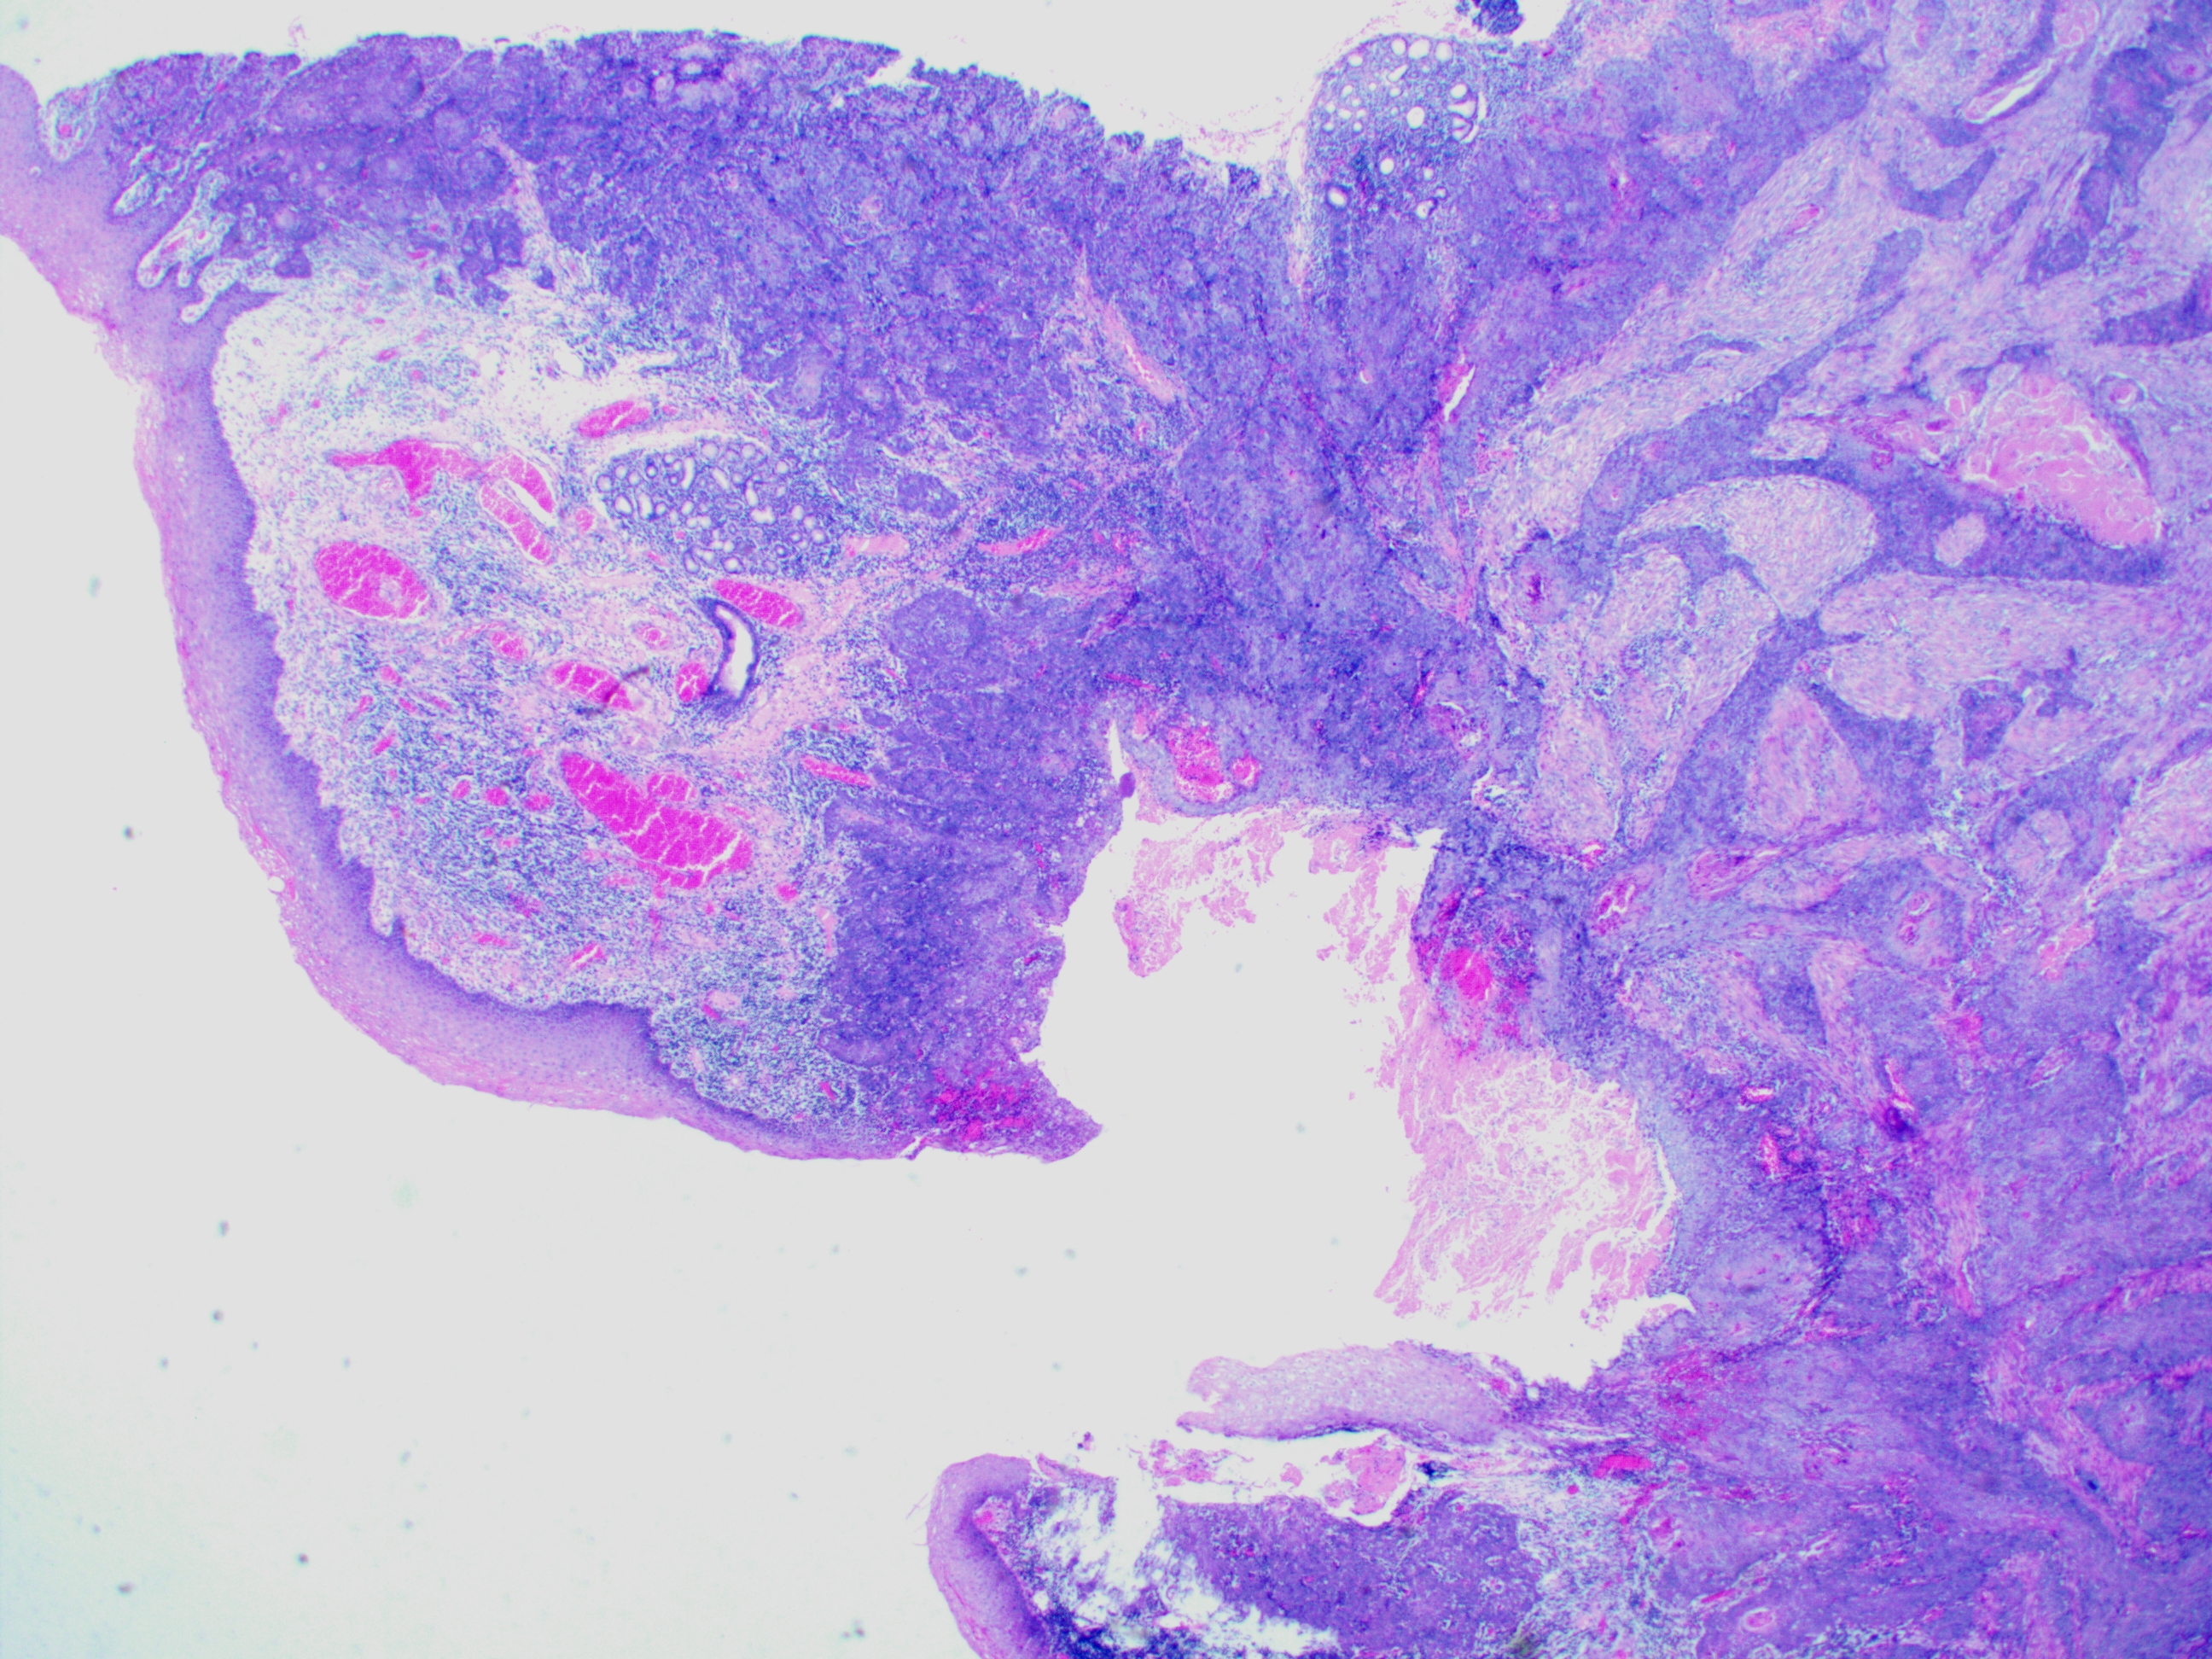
View 1: ×20.
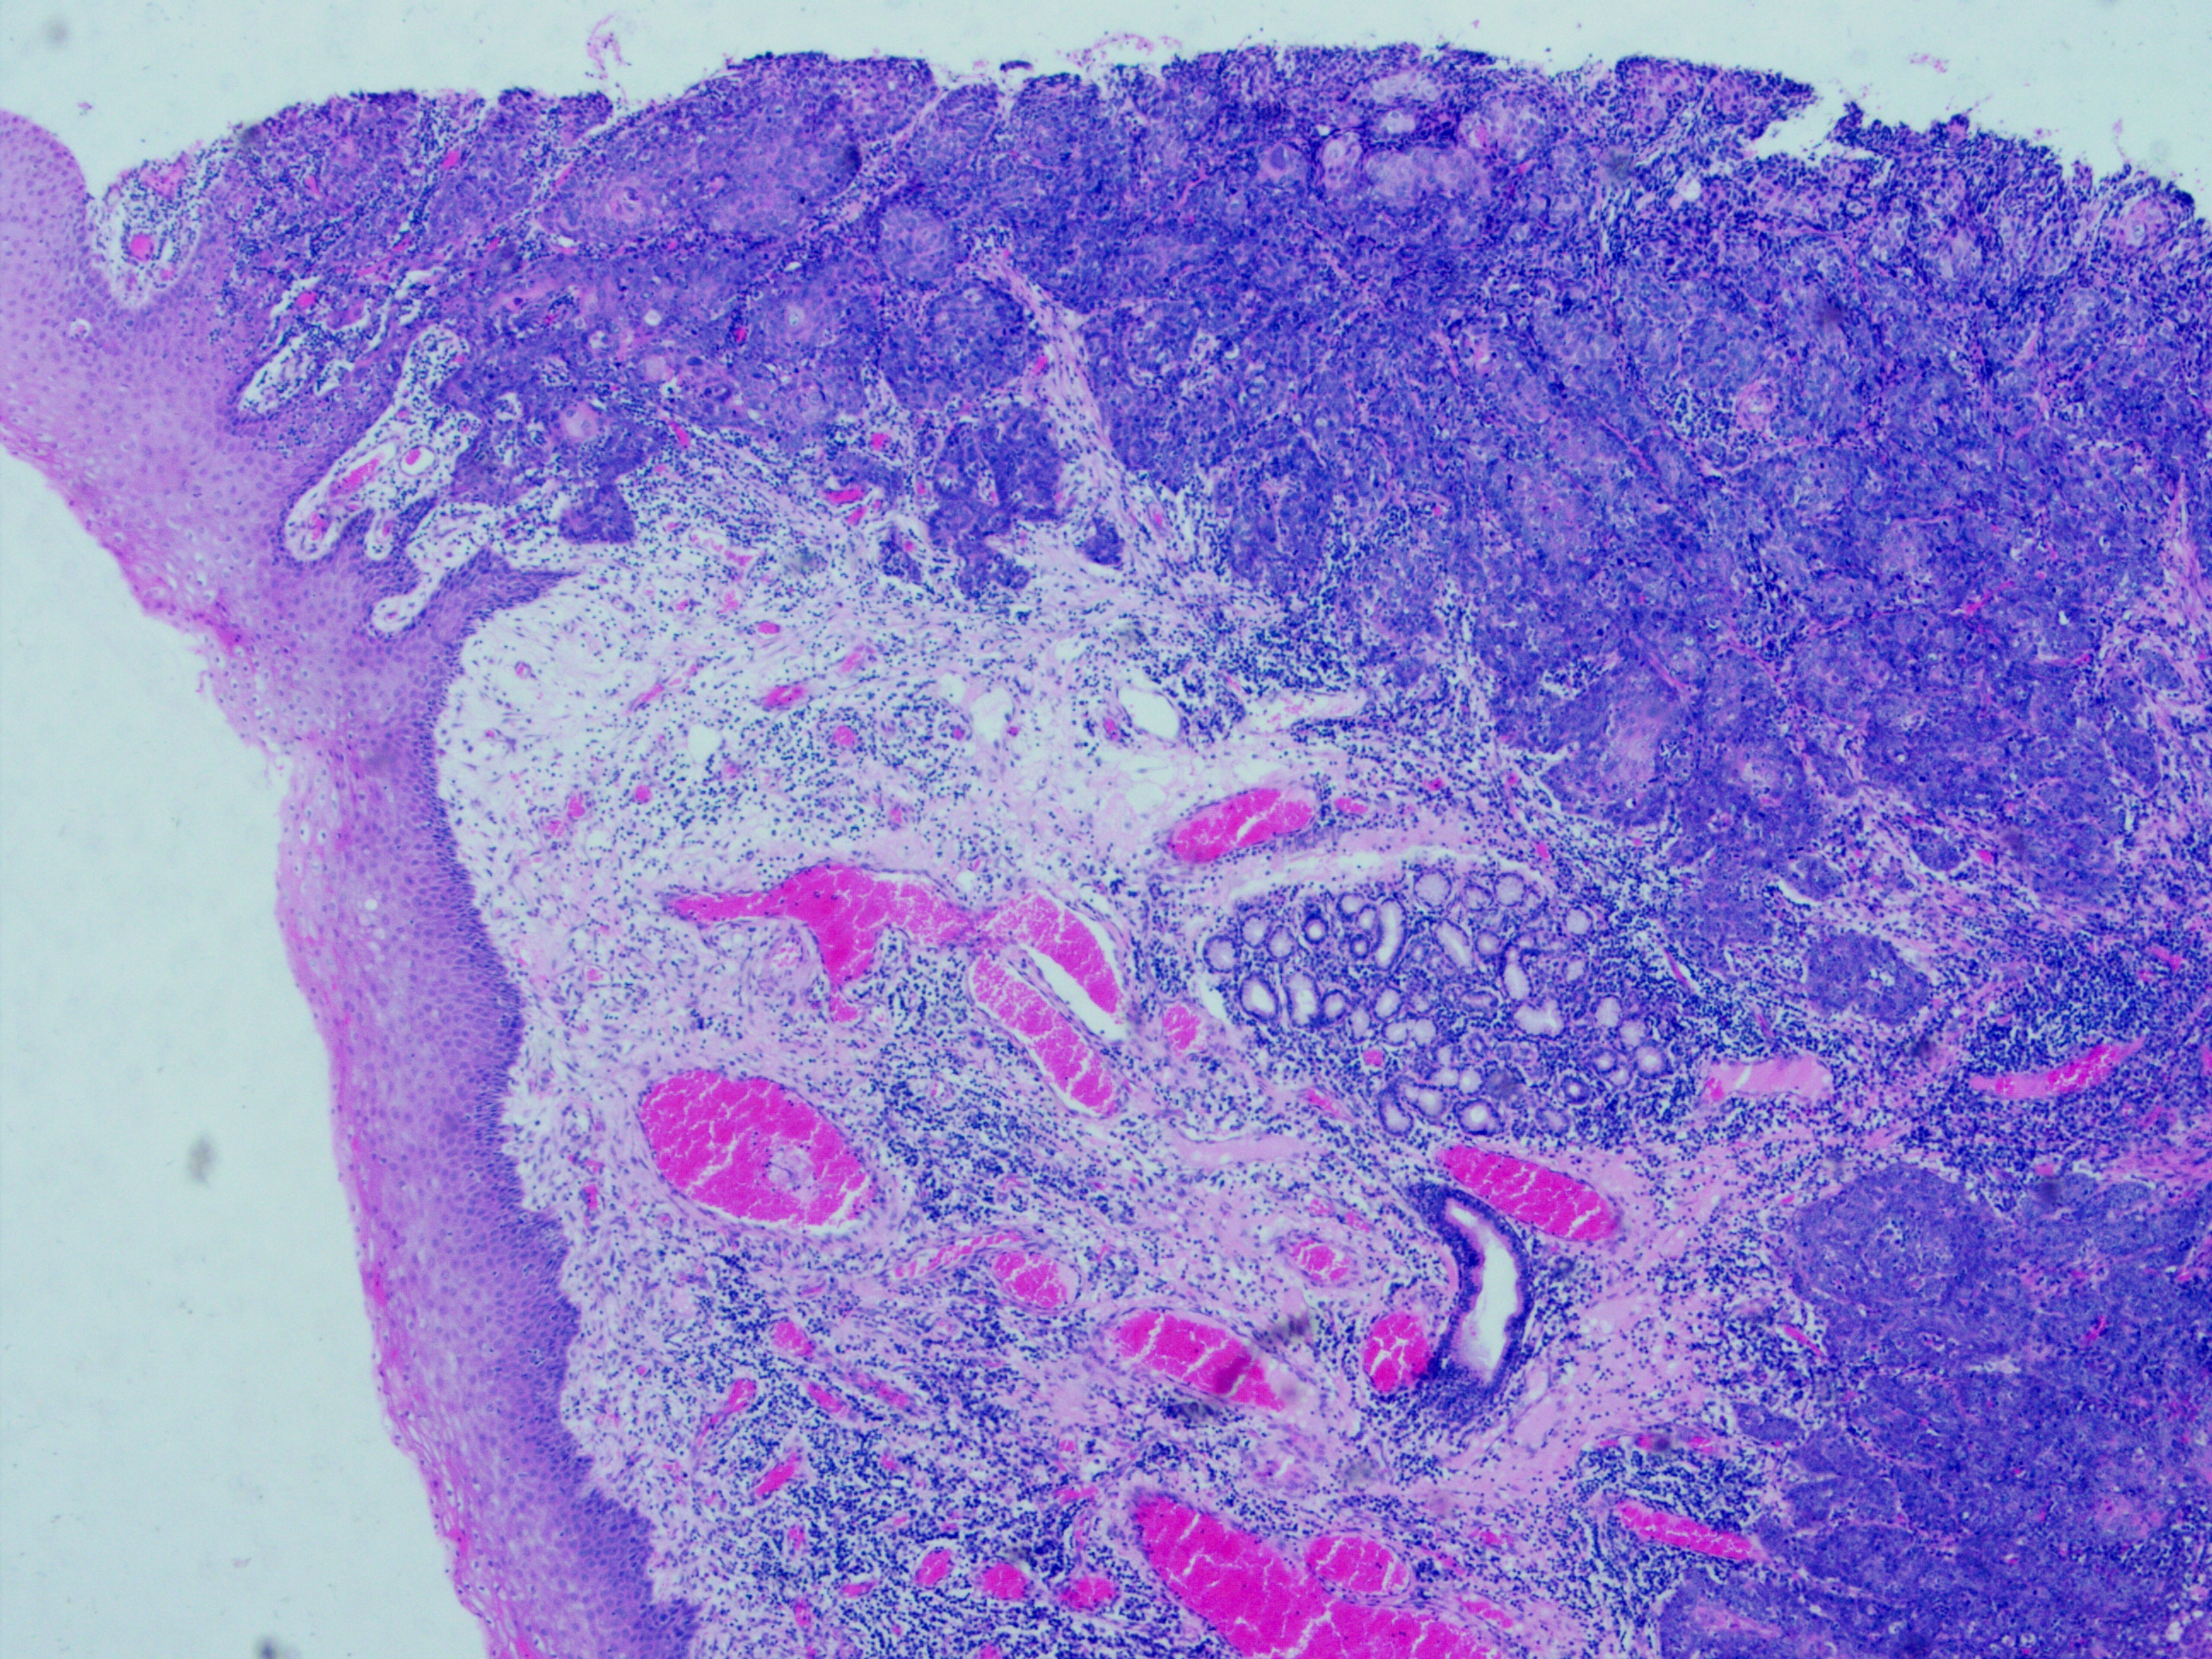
View 2: ×40.
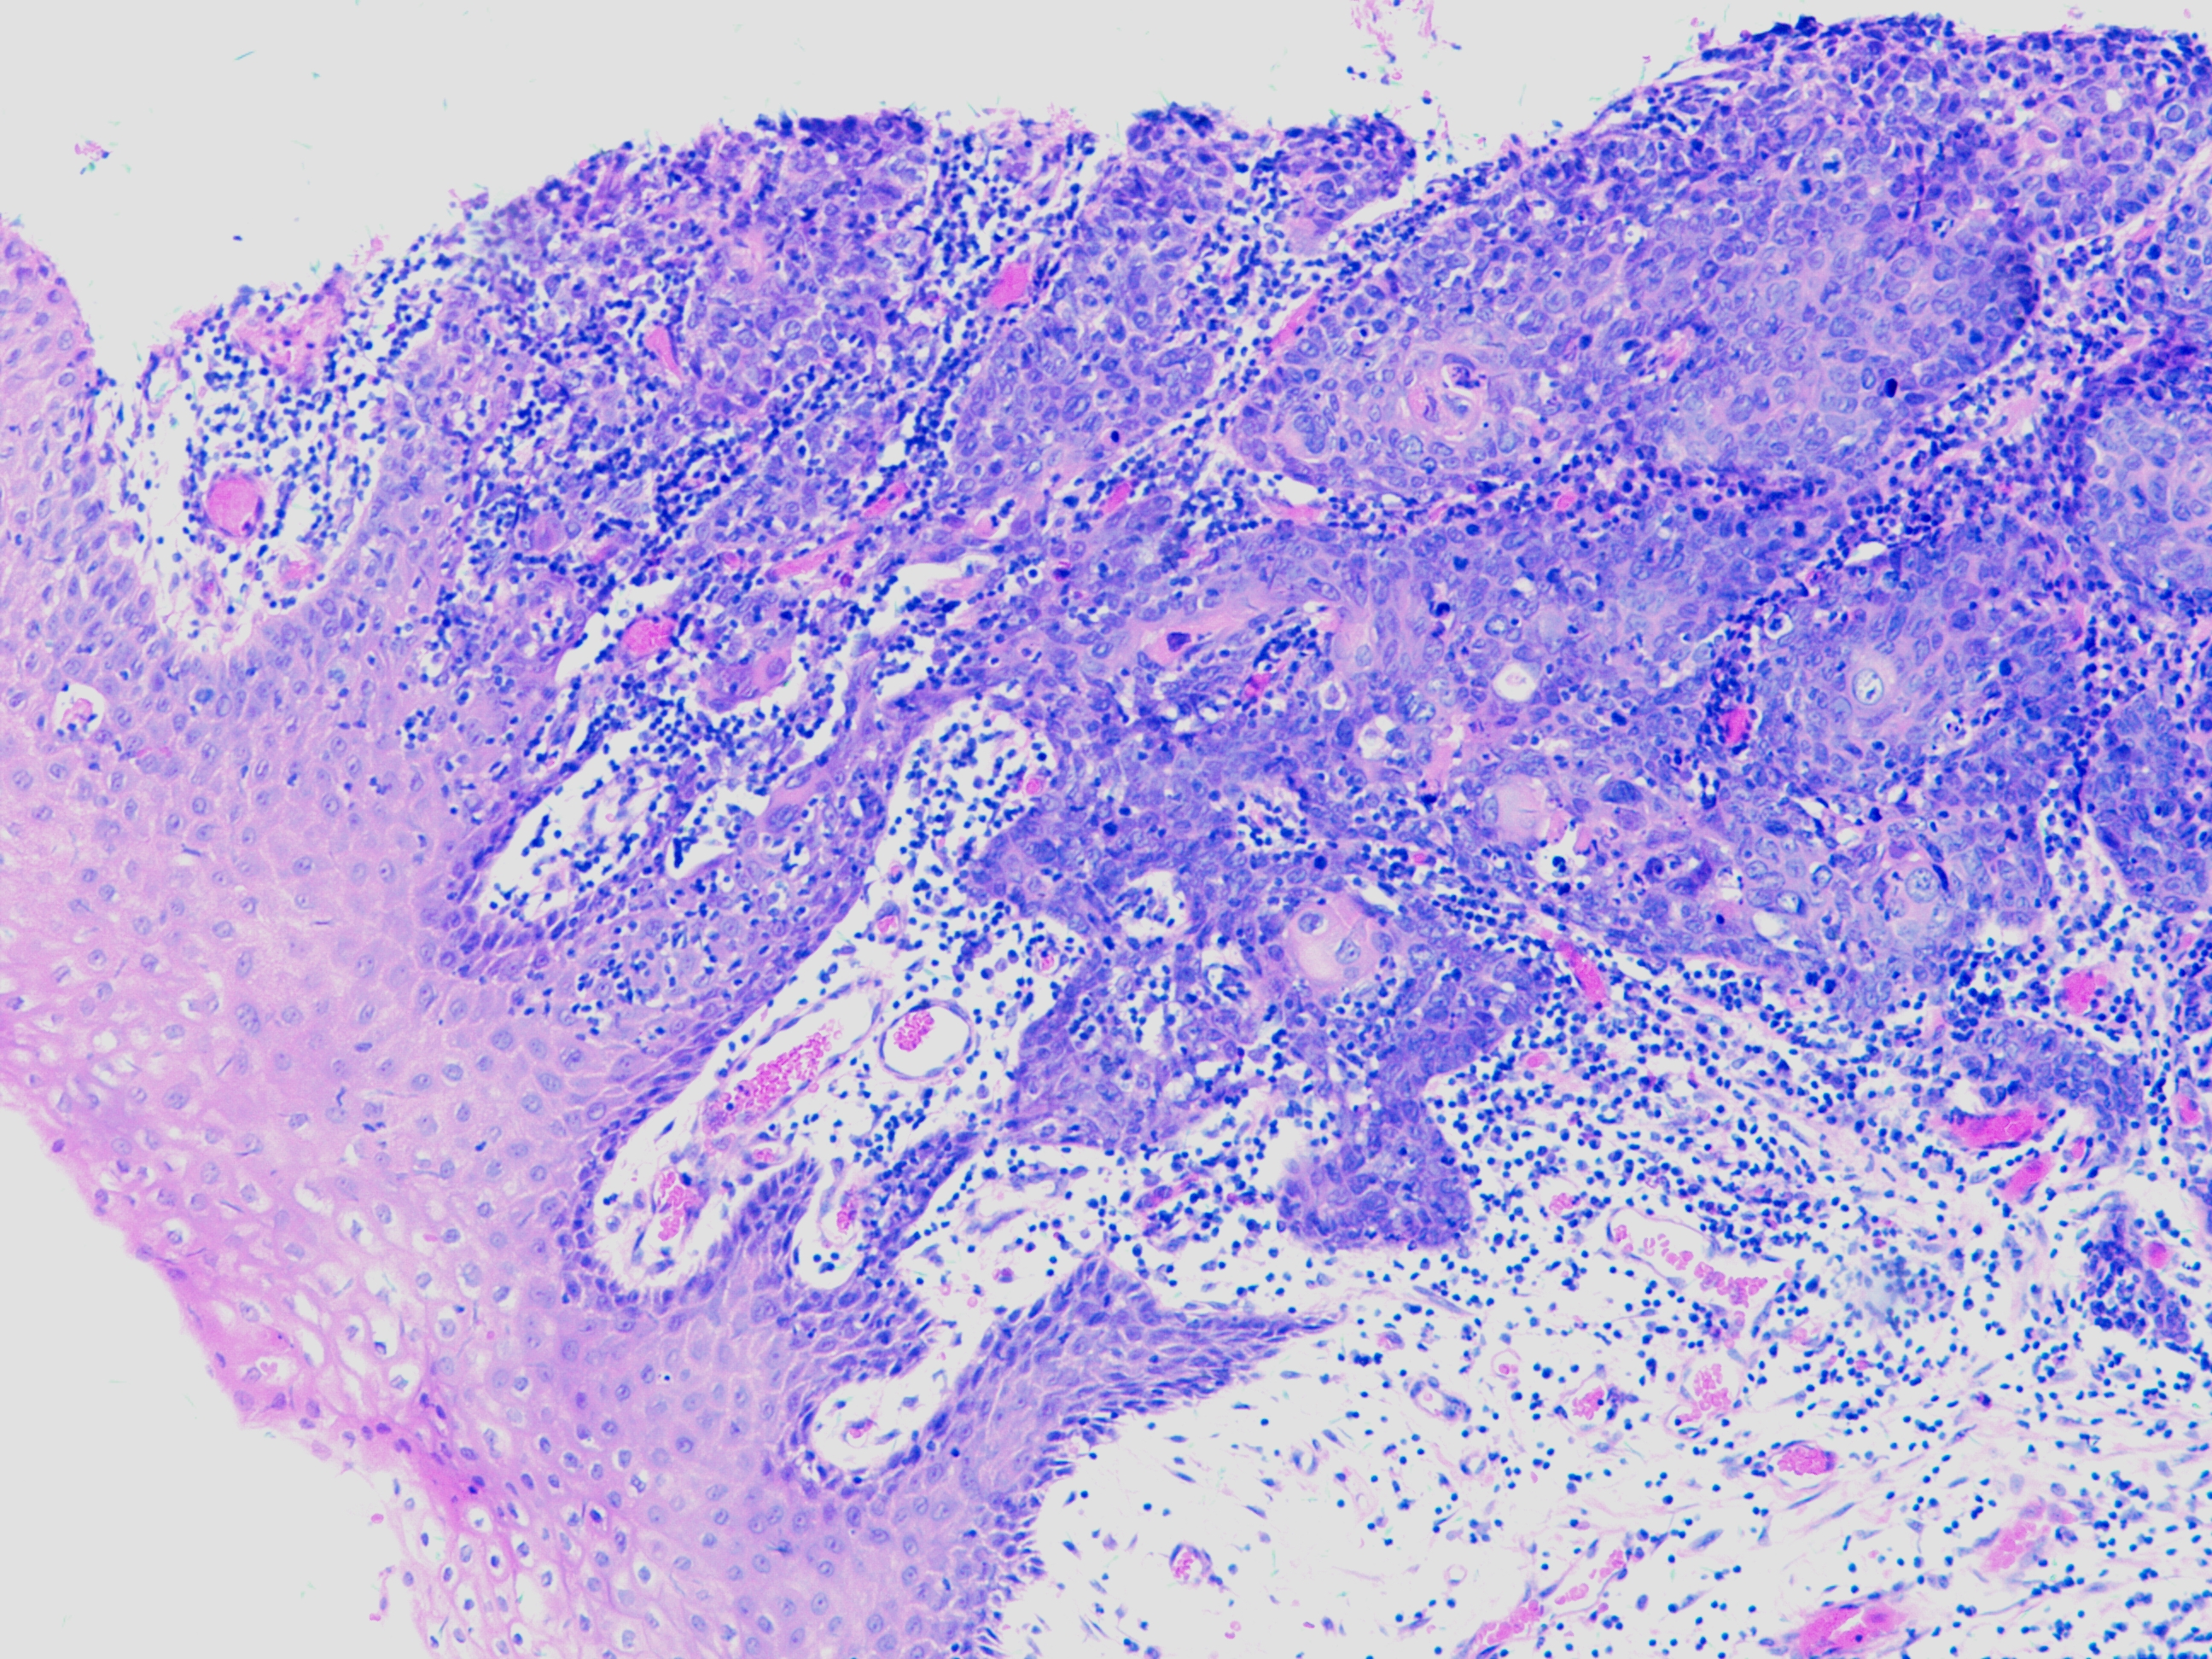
View 3: ×100.
H&E-stained tissue from a patient who had surgery for a lesion of the oropharynx or palate. The photos show the tumor.
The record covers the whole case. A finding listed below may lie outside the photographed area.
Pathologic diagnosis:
Squamous cell carcinoma, moderately differentiated.
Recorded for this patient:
Recorded findings include metastasis to head and neck lymph nodes. The record shows no perineural invasion or vascular invasion. The resection margin was clear of tumor.